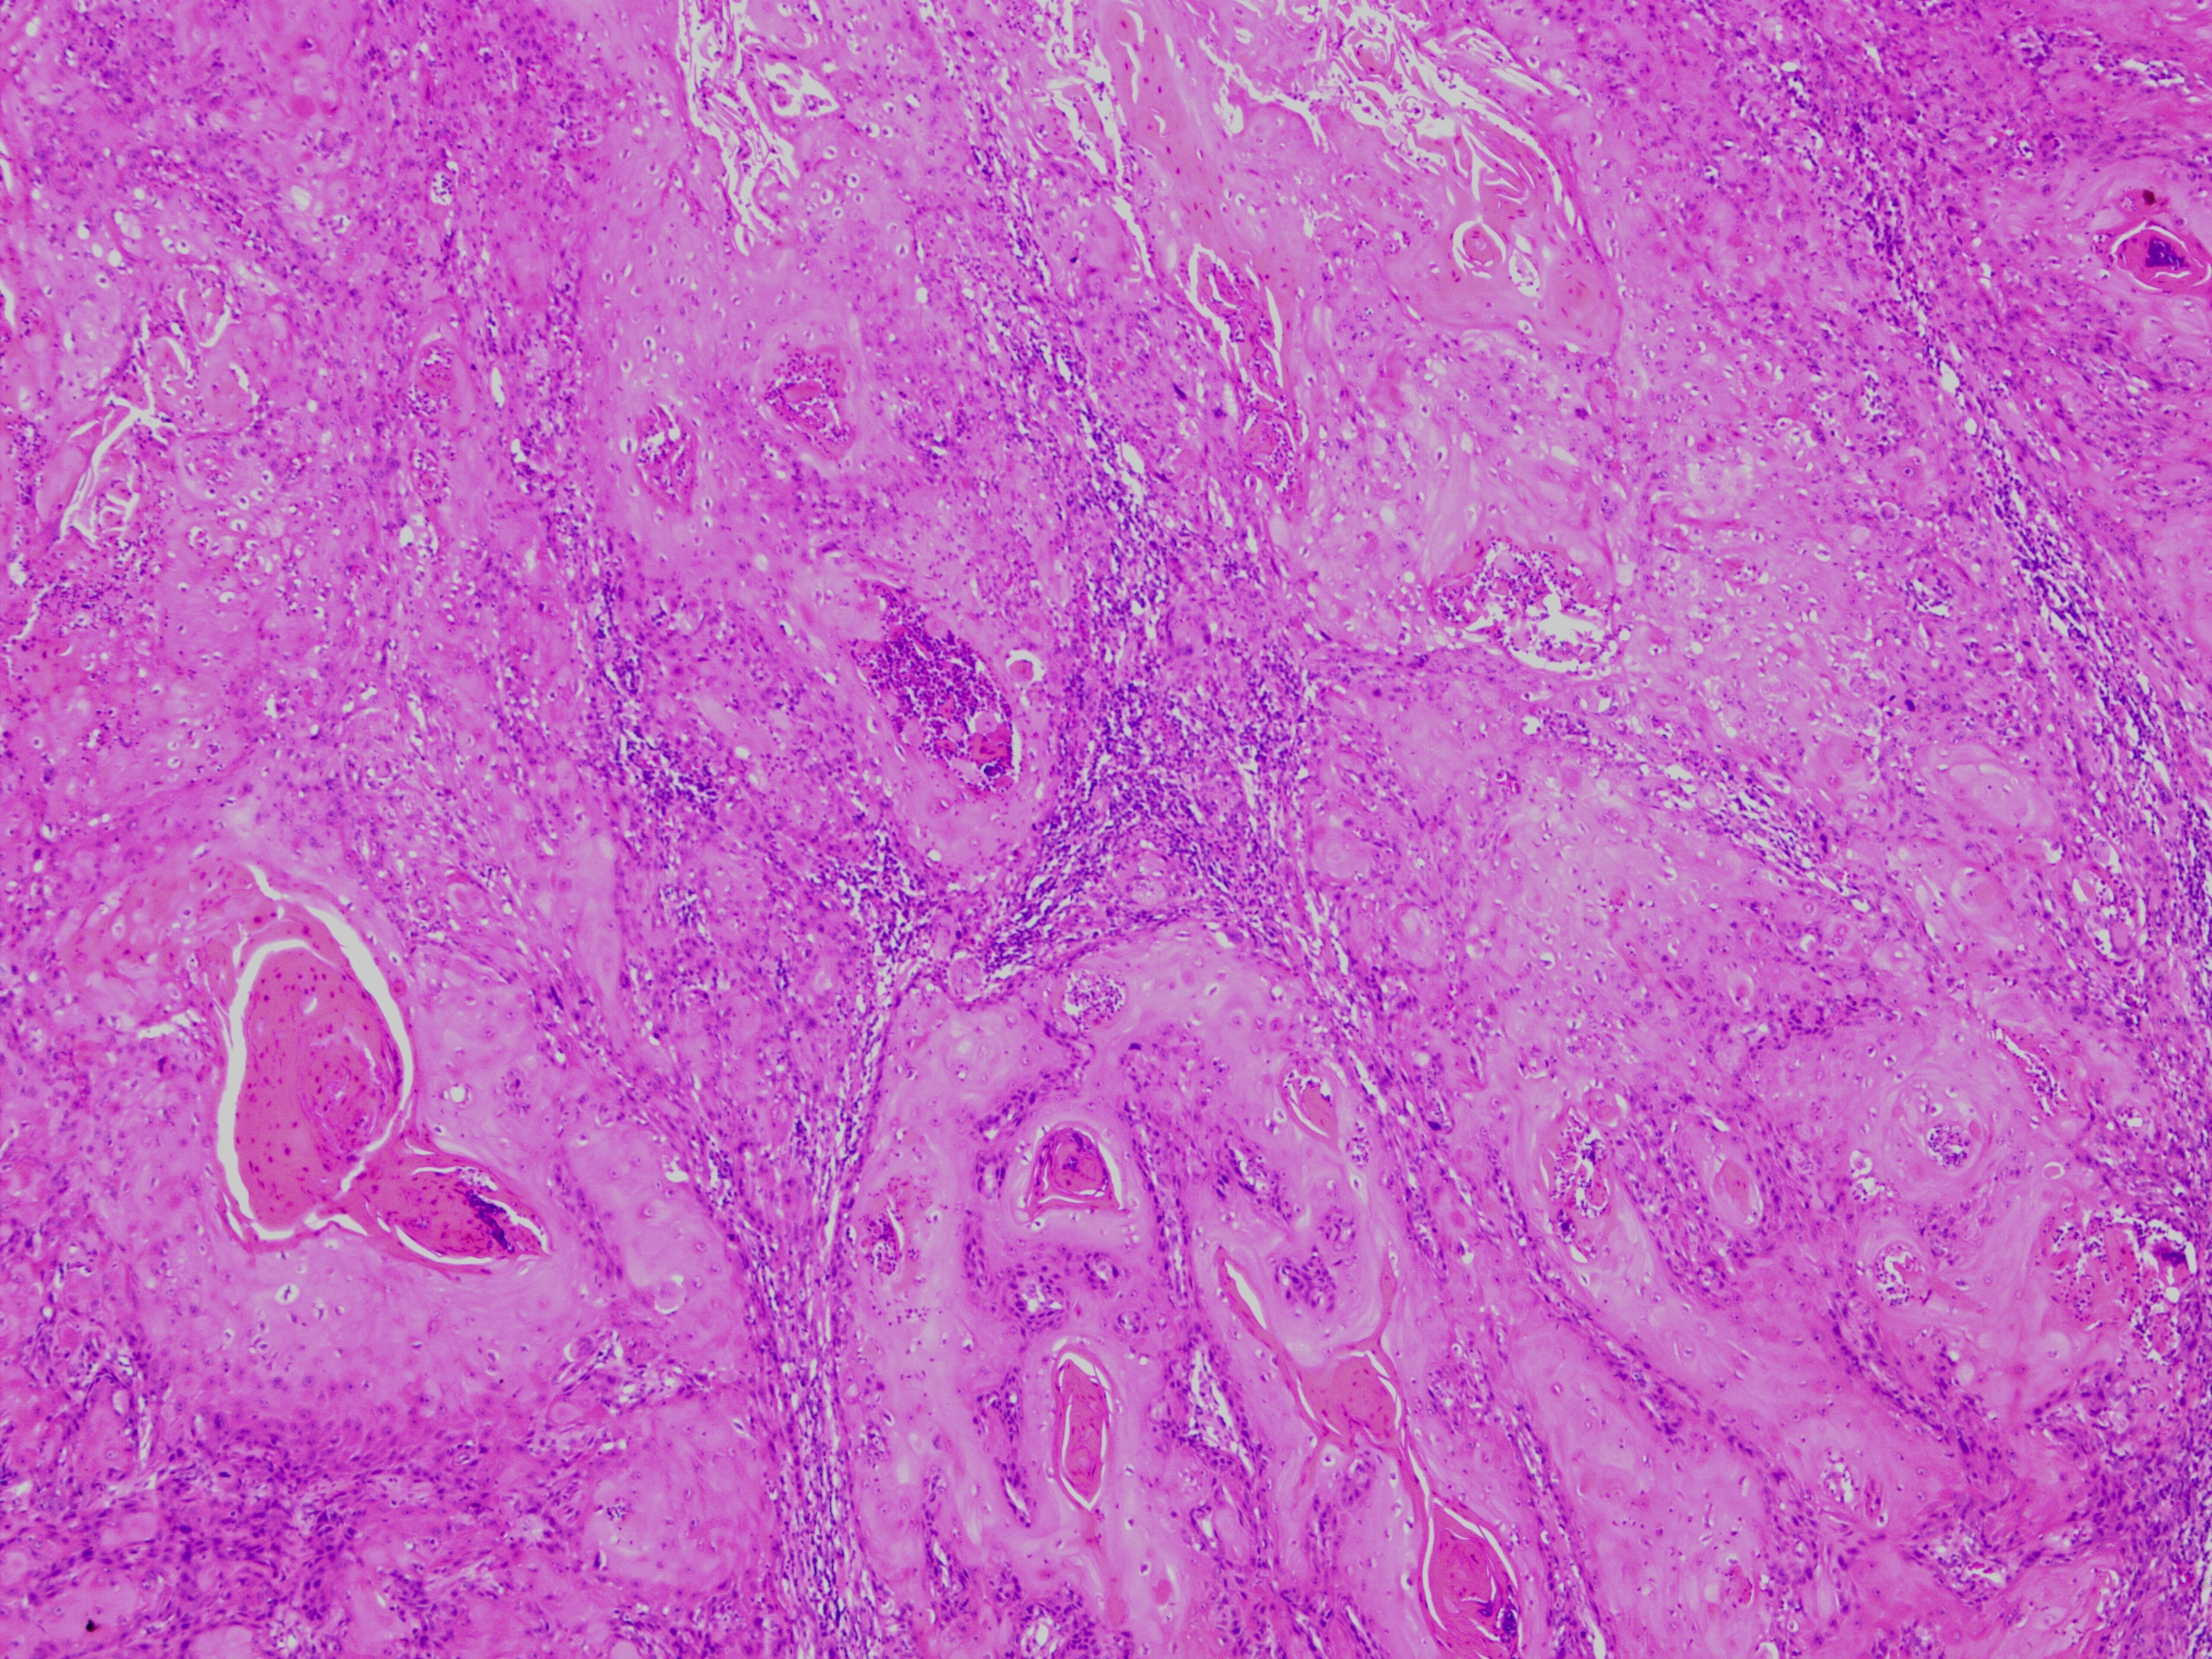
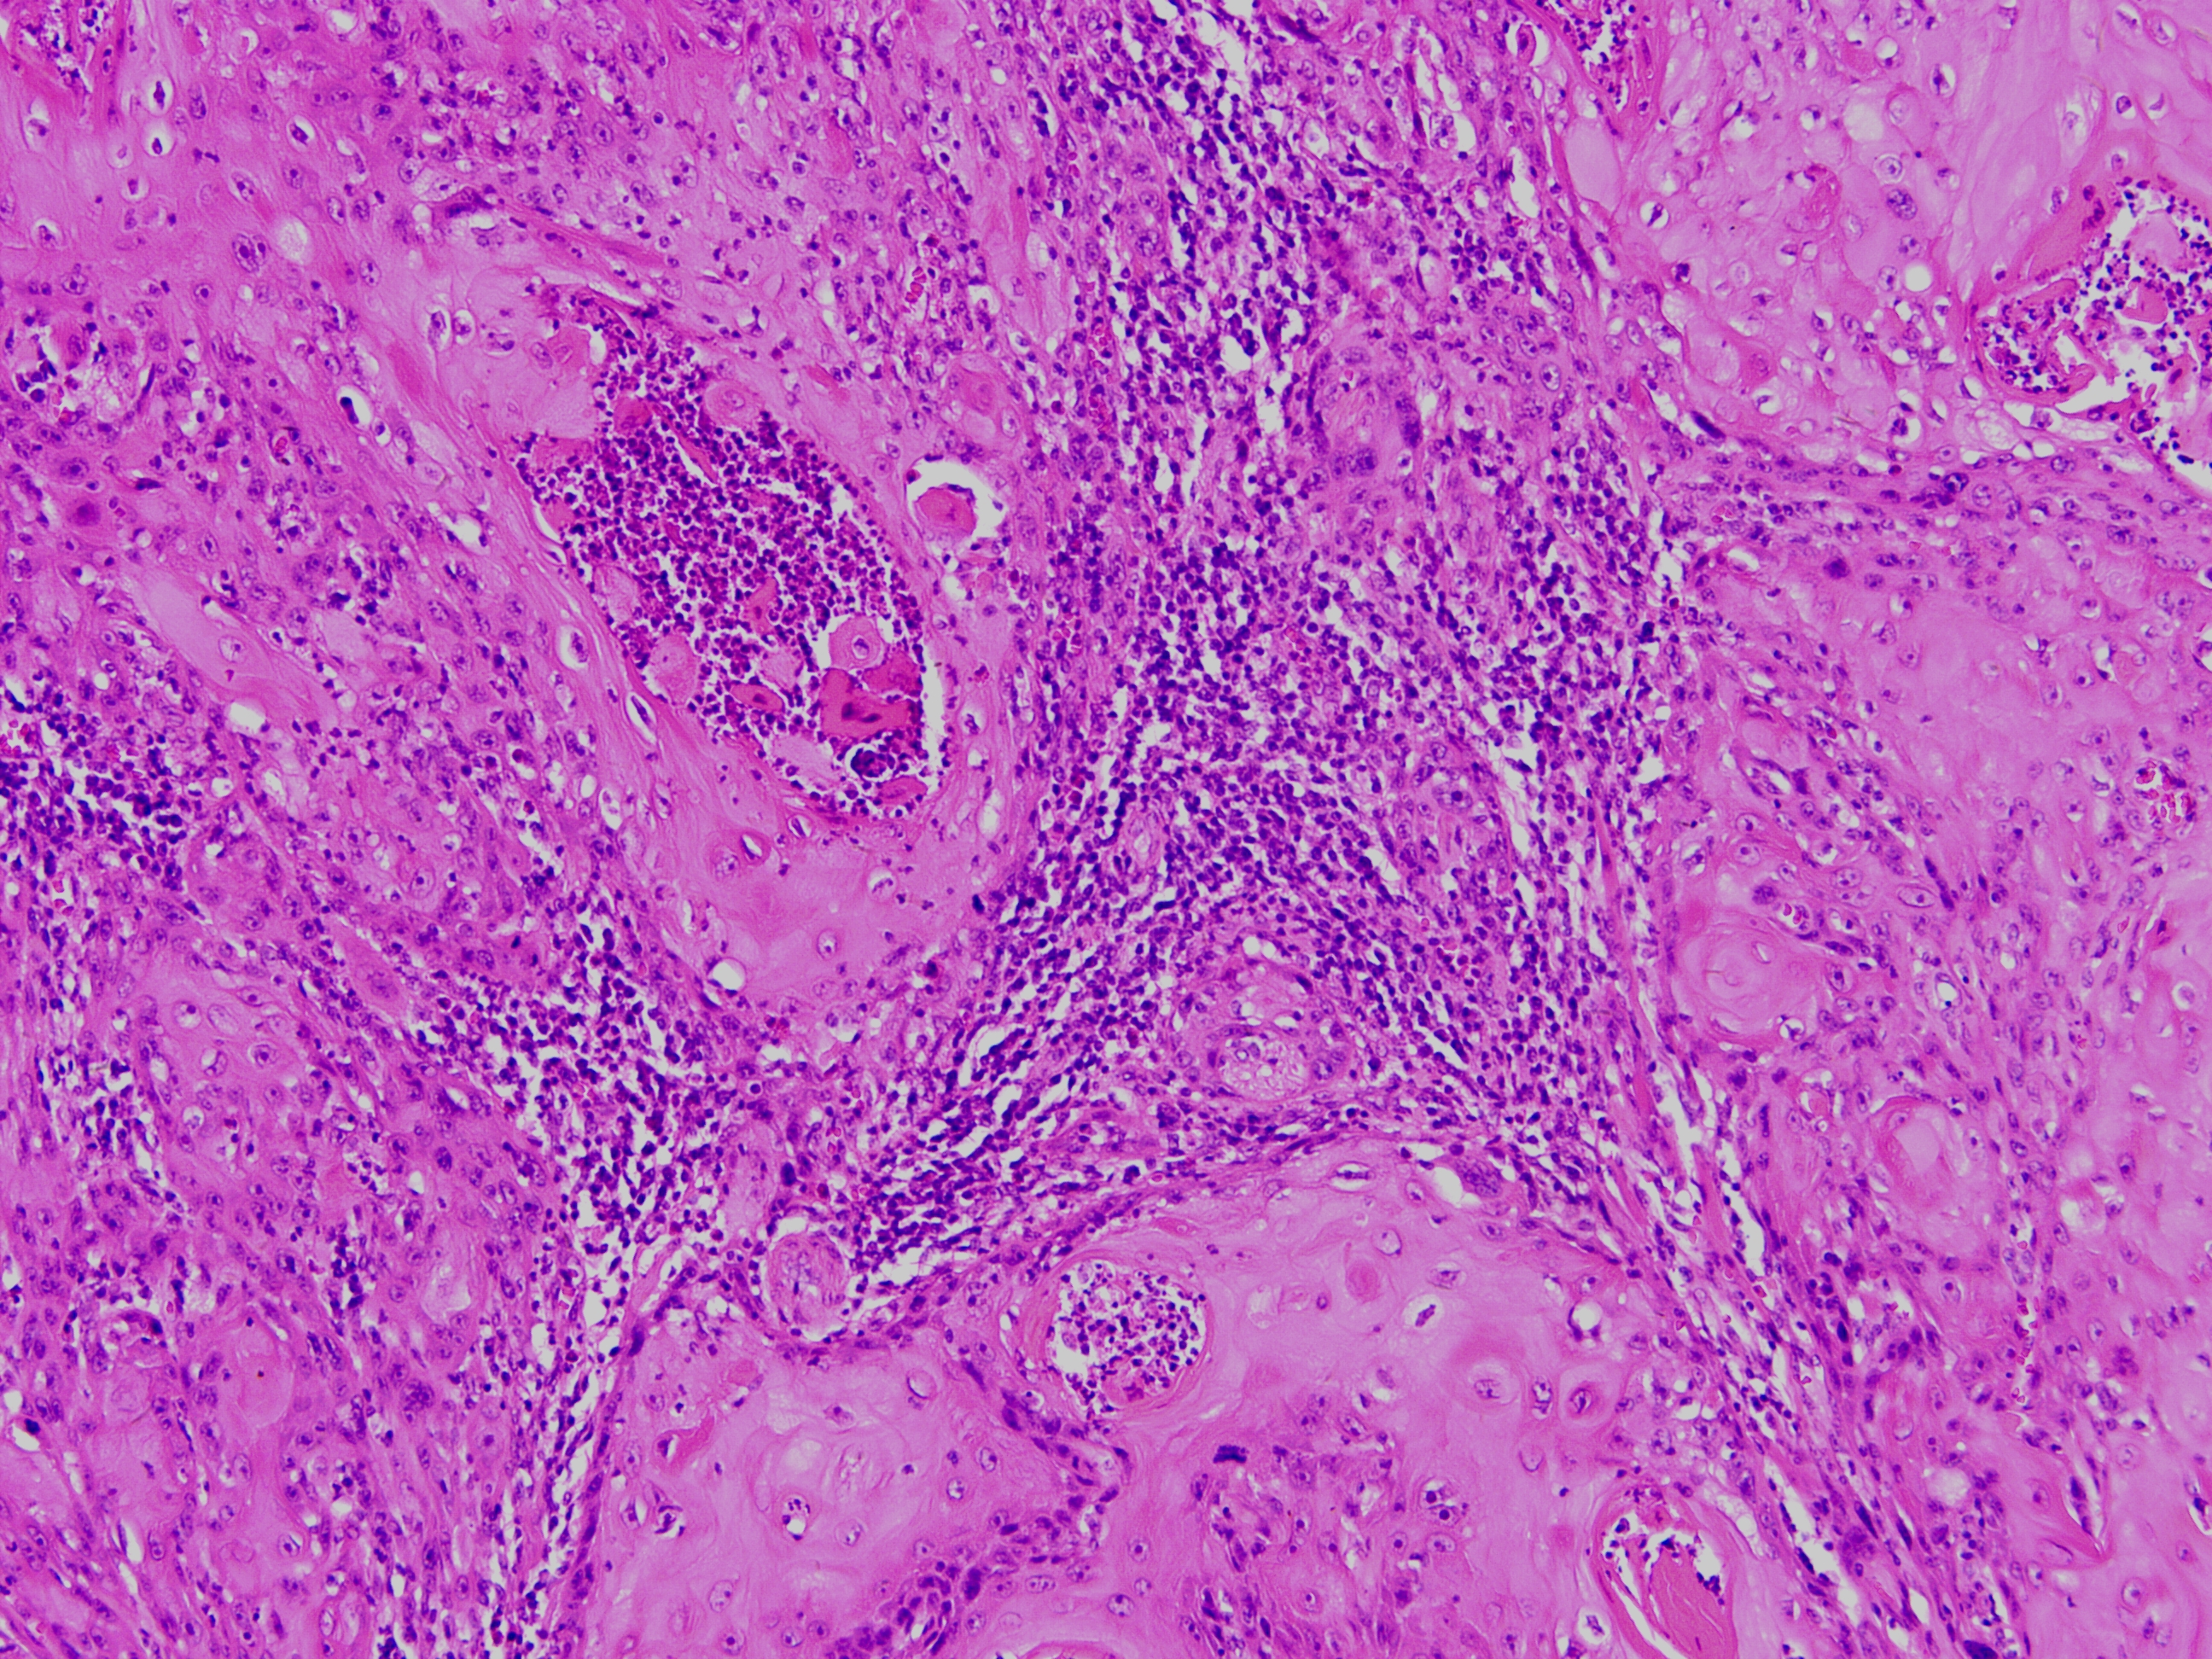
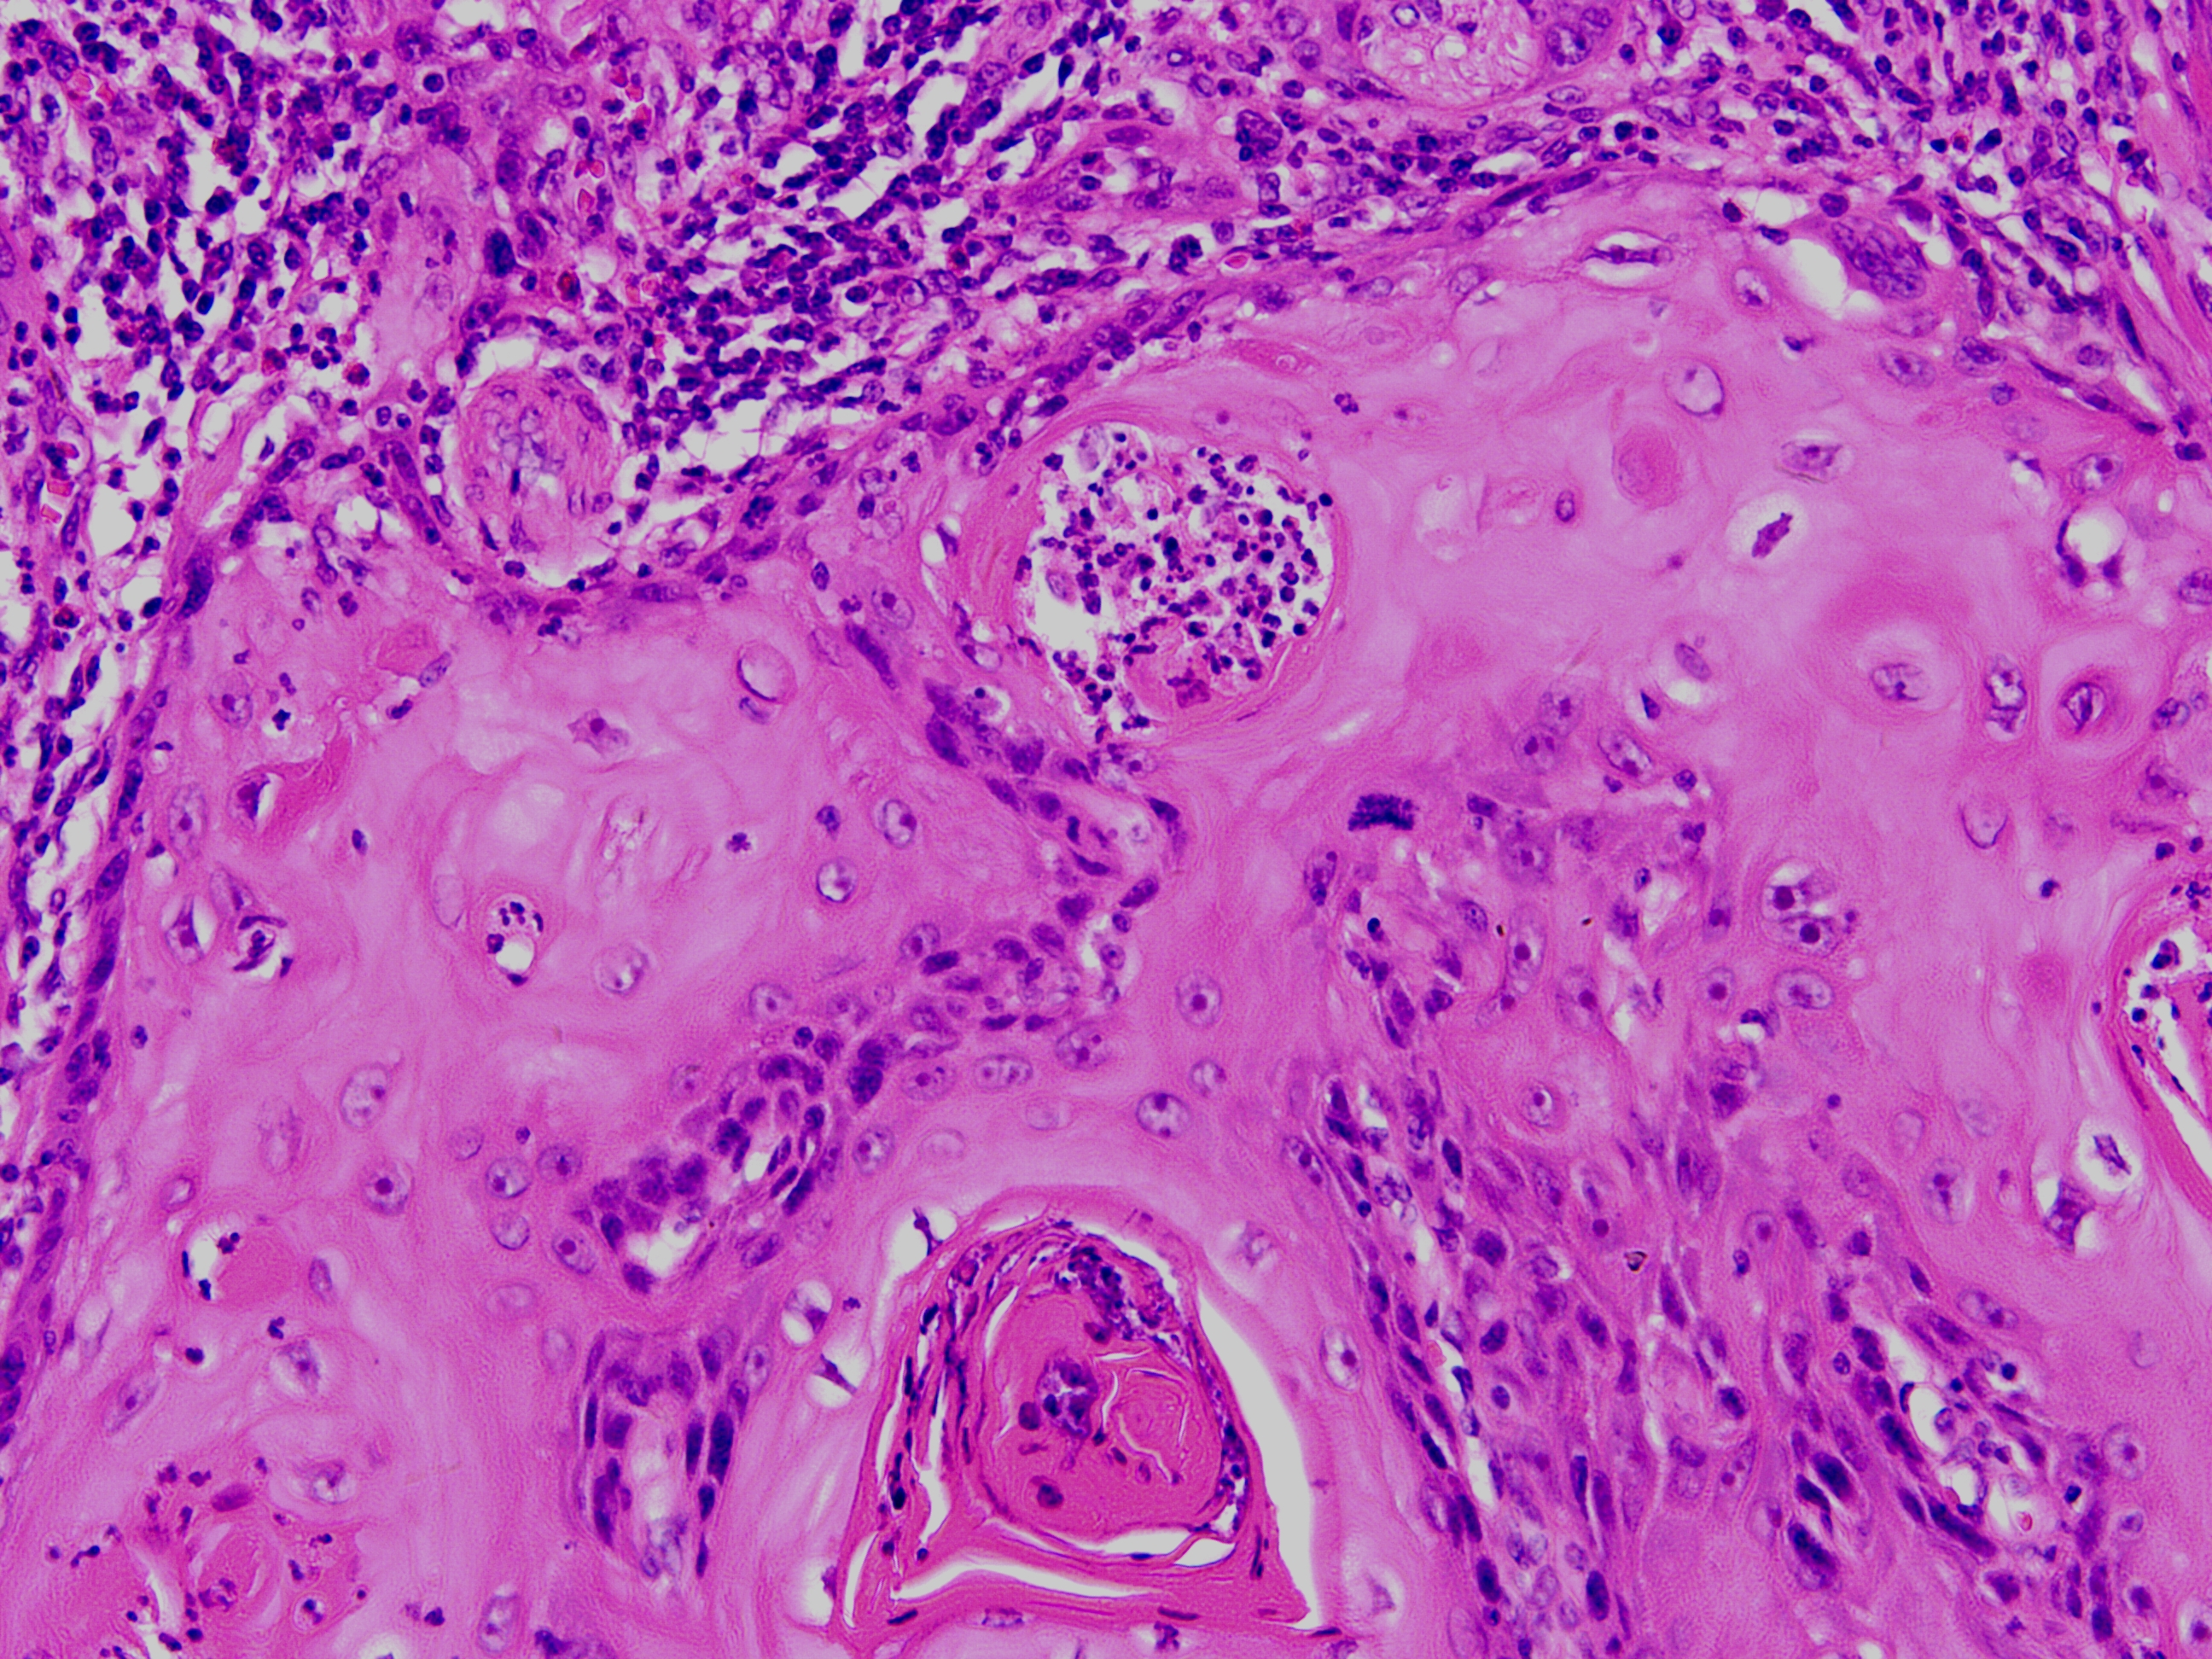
H&E section from the tongue showing the center of the lesion at ×40, ×100 and ×200, in that order.
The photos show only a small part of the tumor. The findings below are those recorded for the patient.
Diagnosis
Squamous cell carcinoma (SCC), moderately differentiated.
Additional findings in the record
The record notes regional lymph node metastasis. The record does not list vascular invasion or perineural invasion (PNI). The resection margin was negative.